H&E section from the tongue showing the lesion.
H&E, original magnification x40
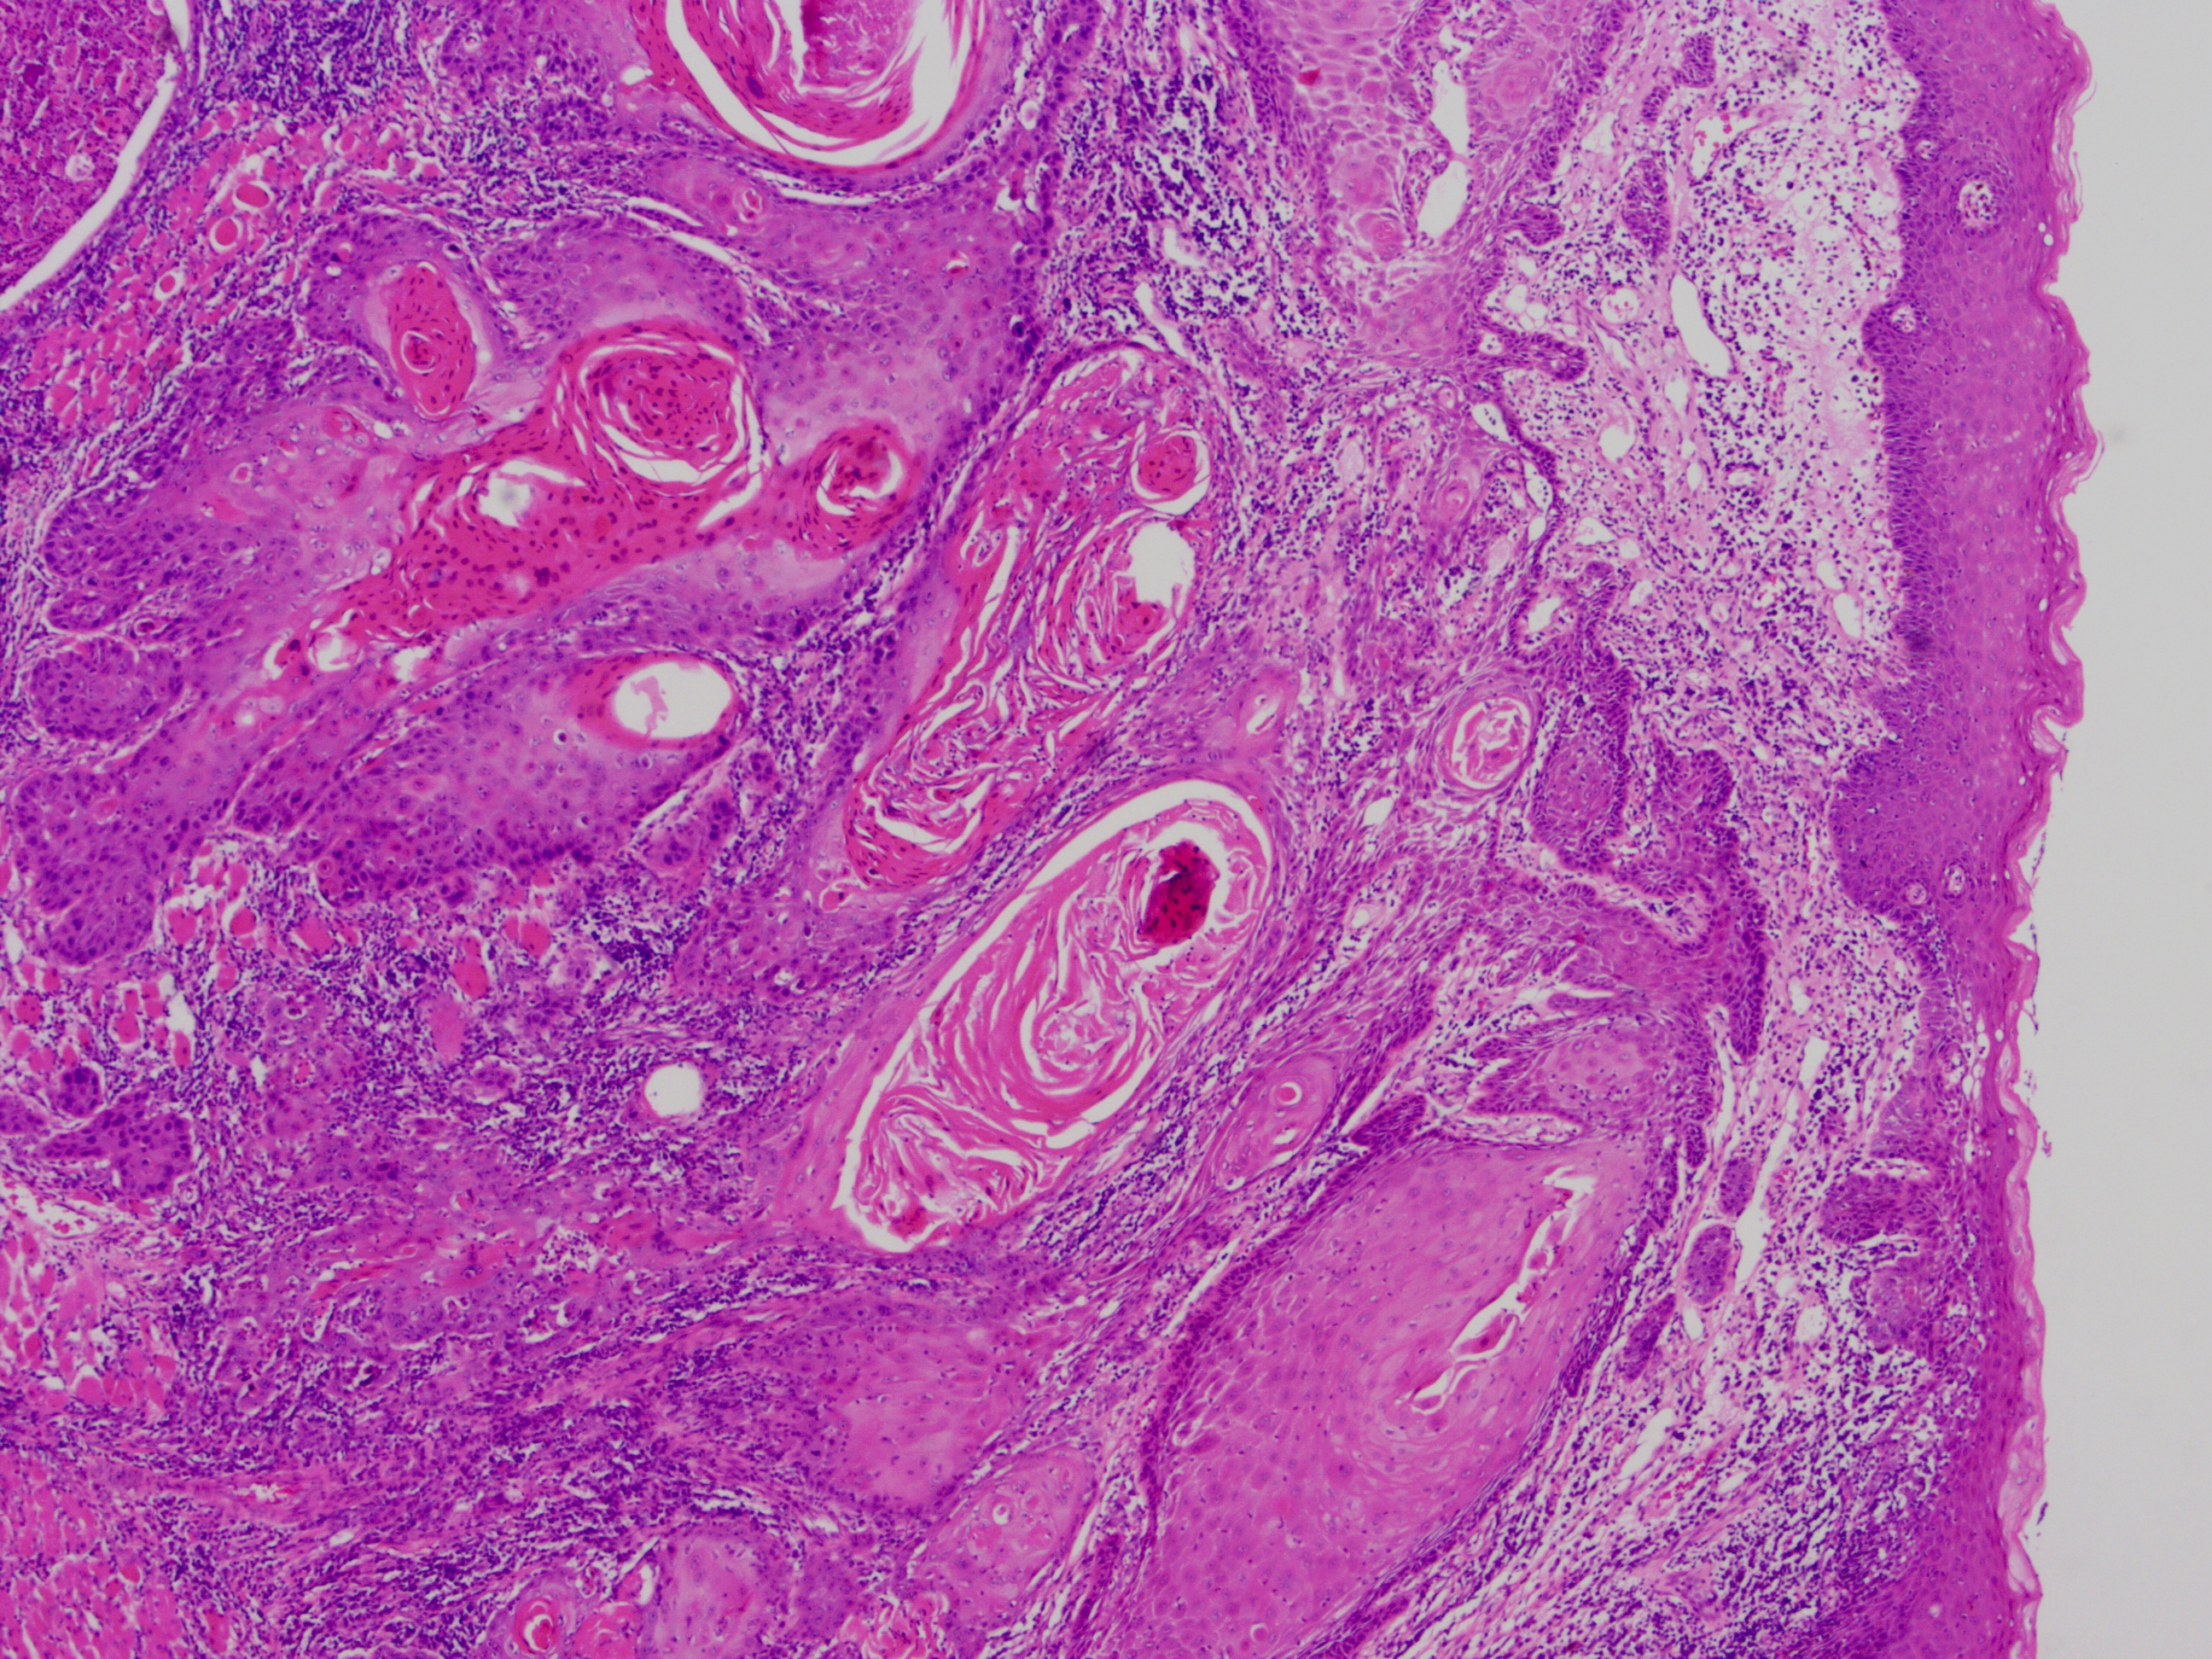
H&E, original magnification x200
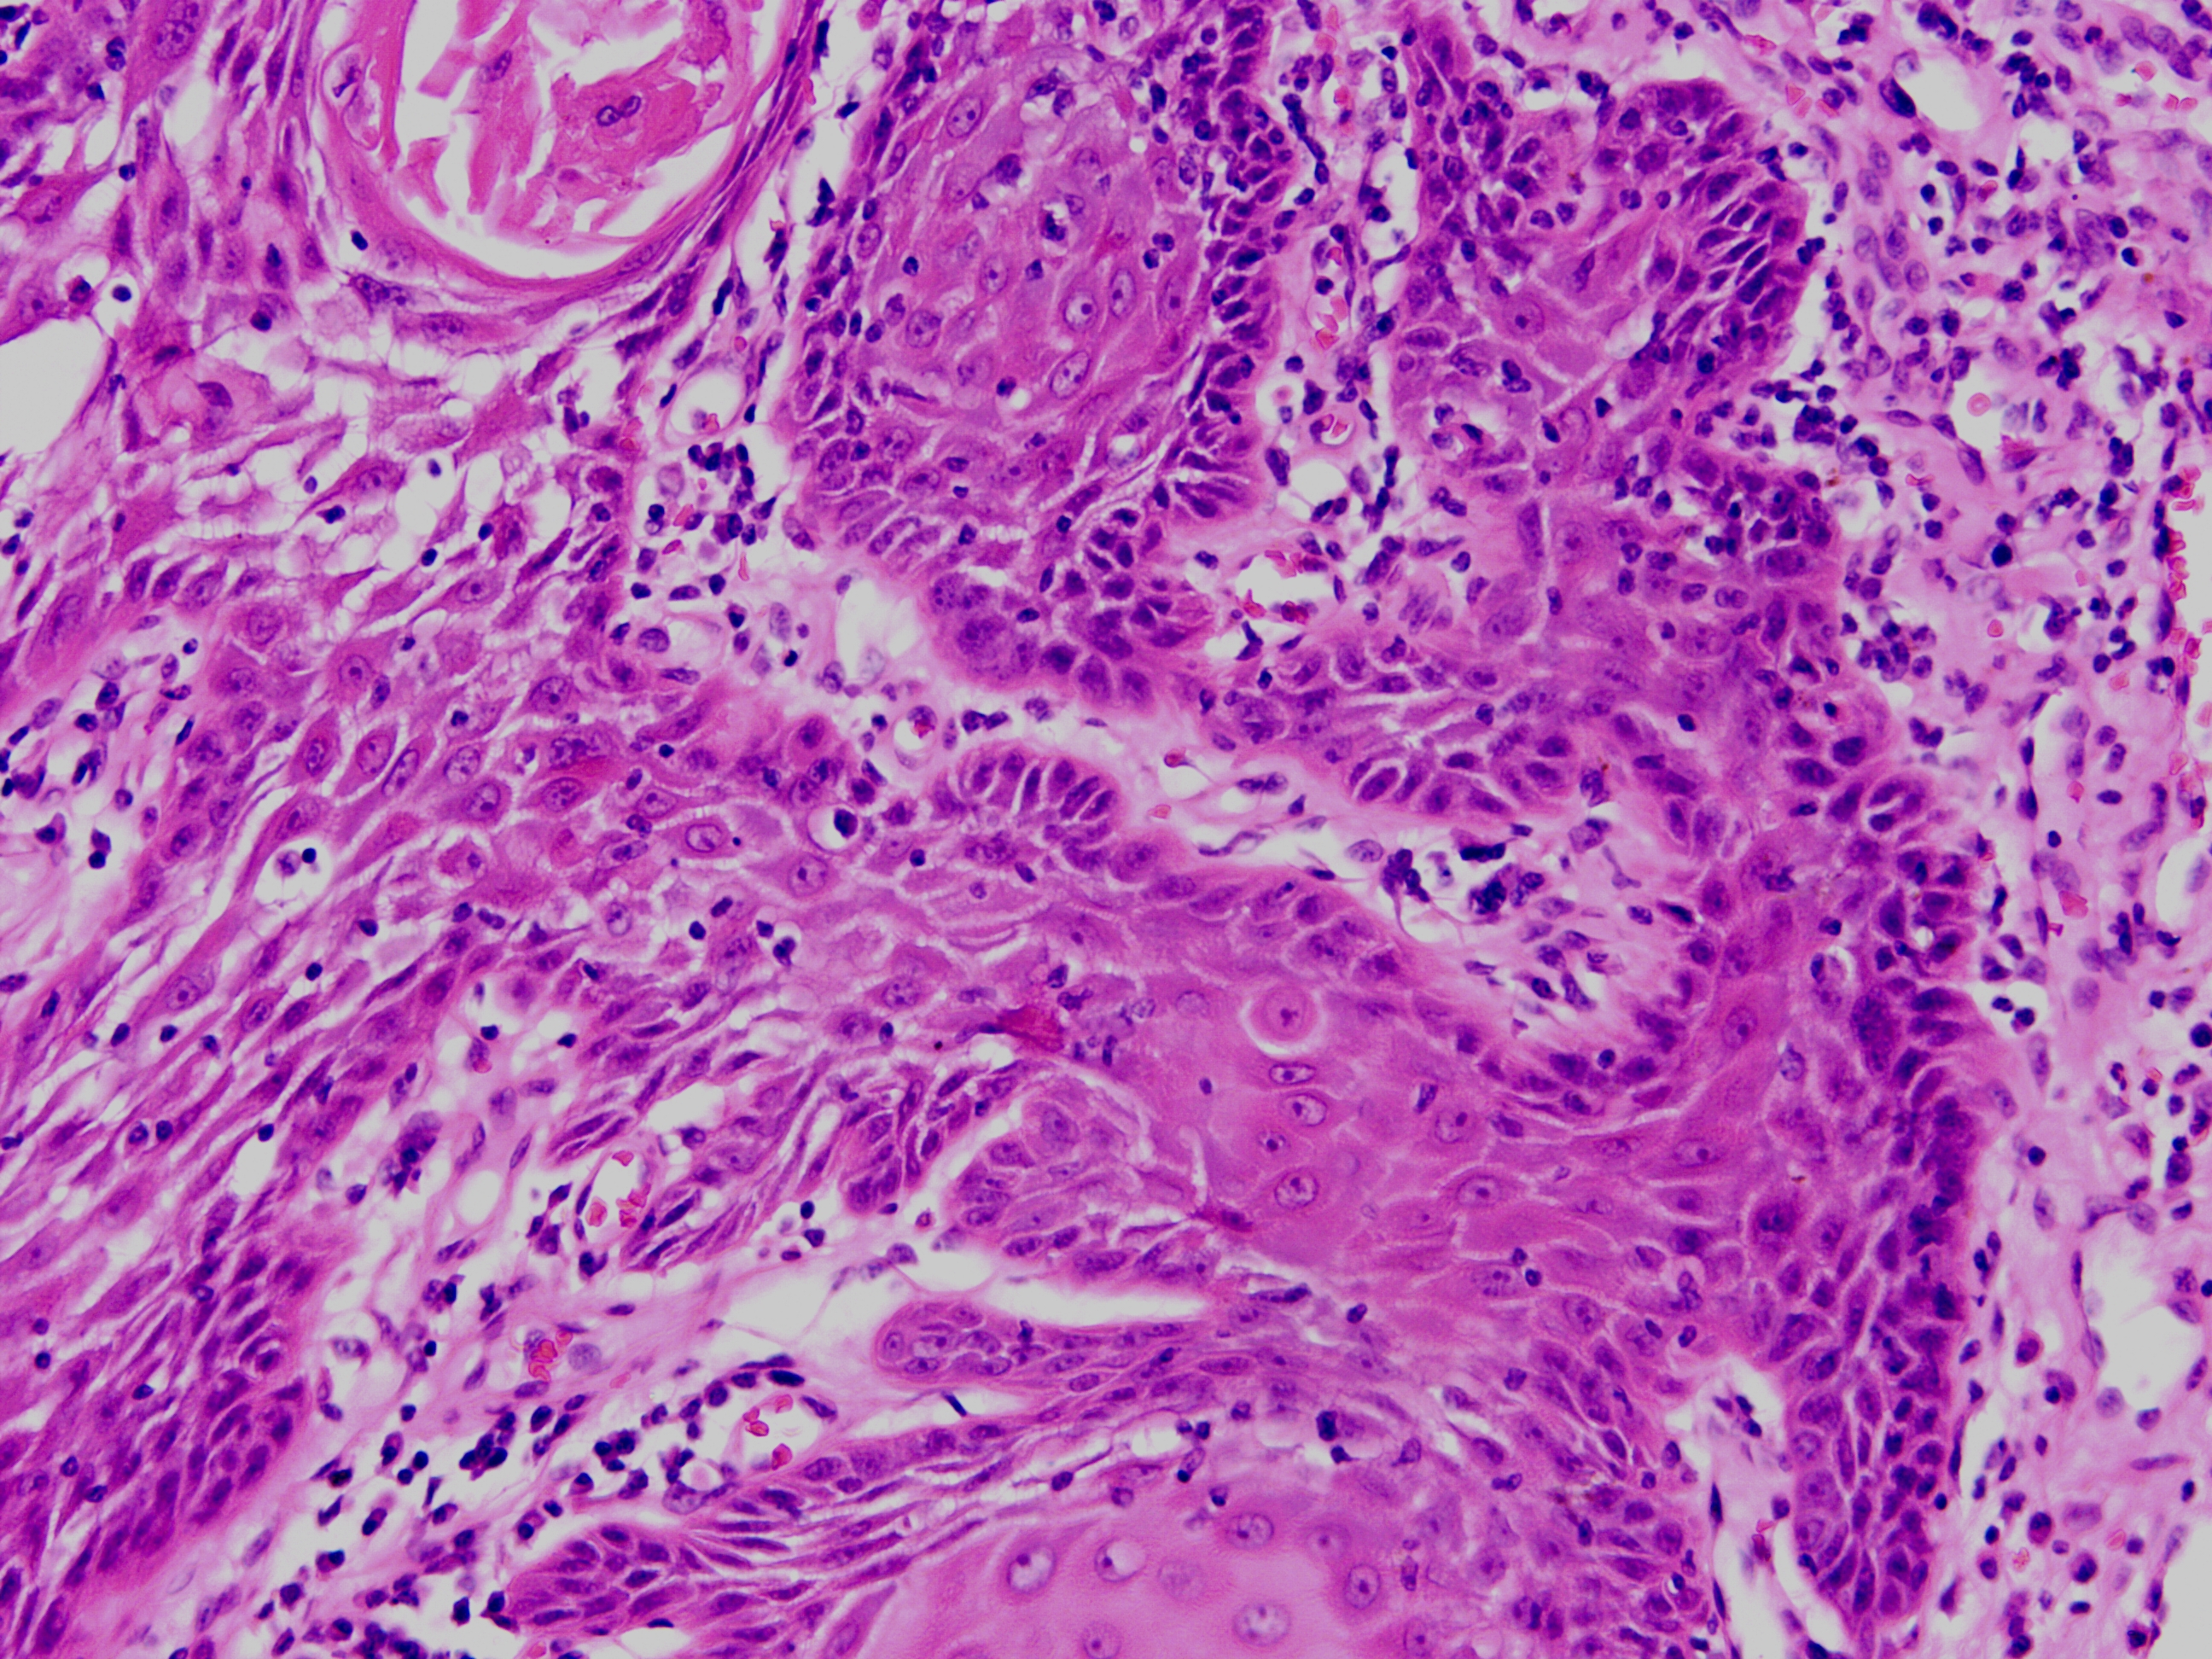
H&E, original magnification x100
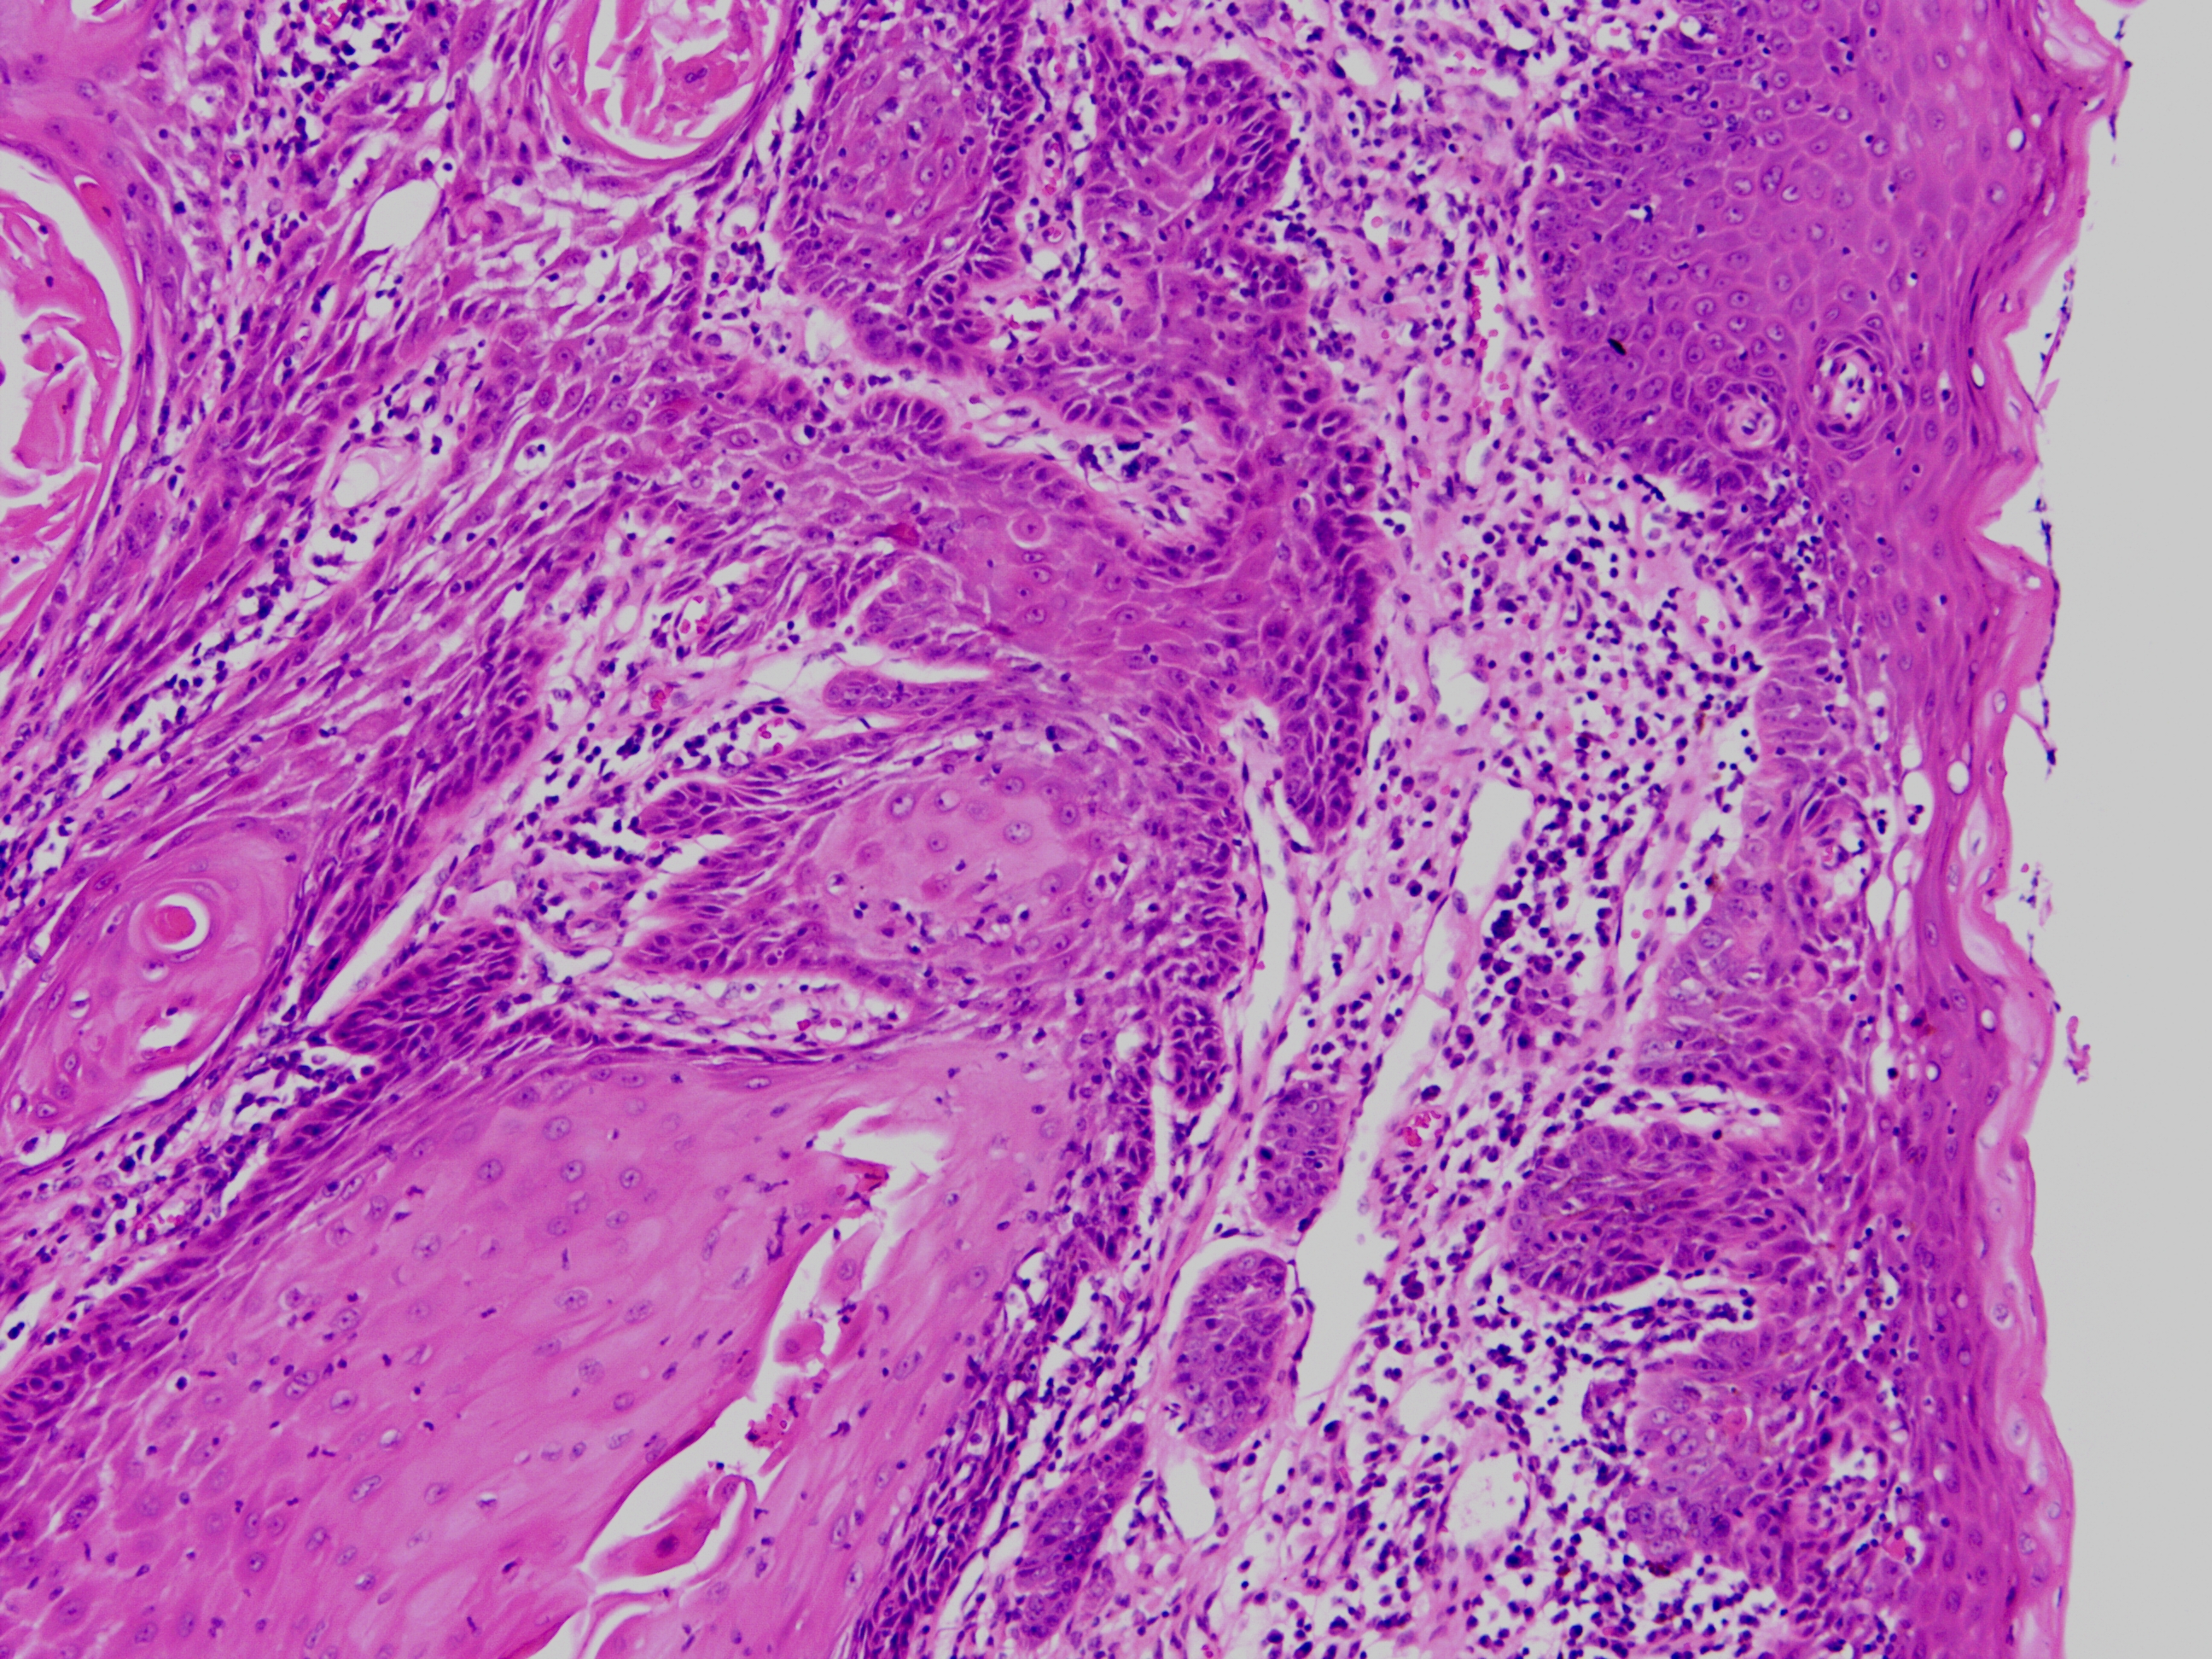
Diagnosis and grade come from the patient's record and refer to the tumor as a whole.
The tumor was diagnosed as oral squamous cell carcinoma, well differentiated.